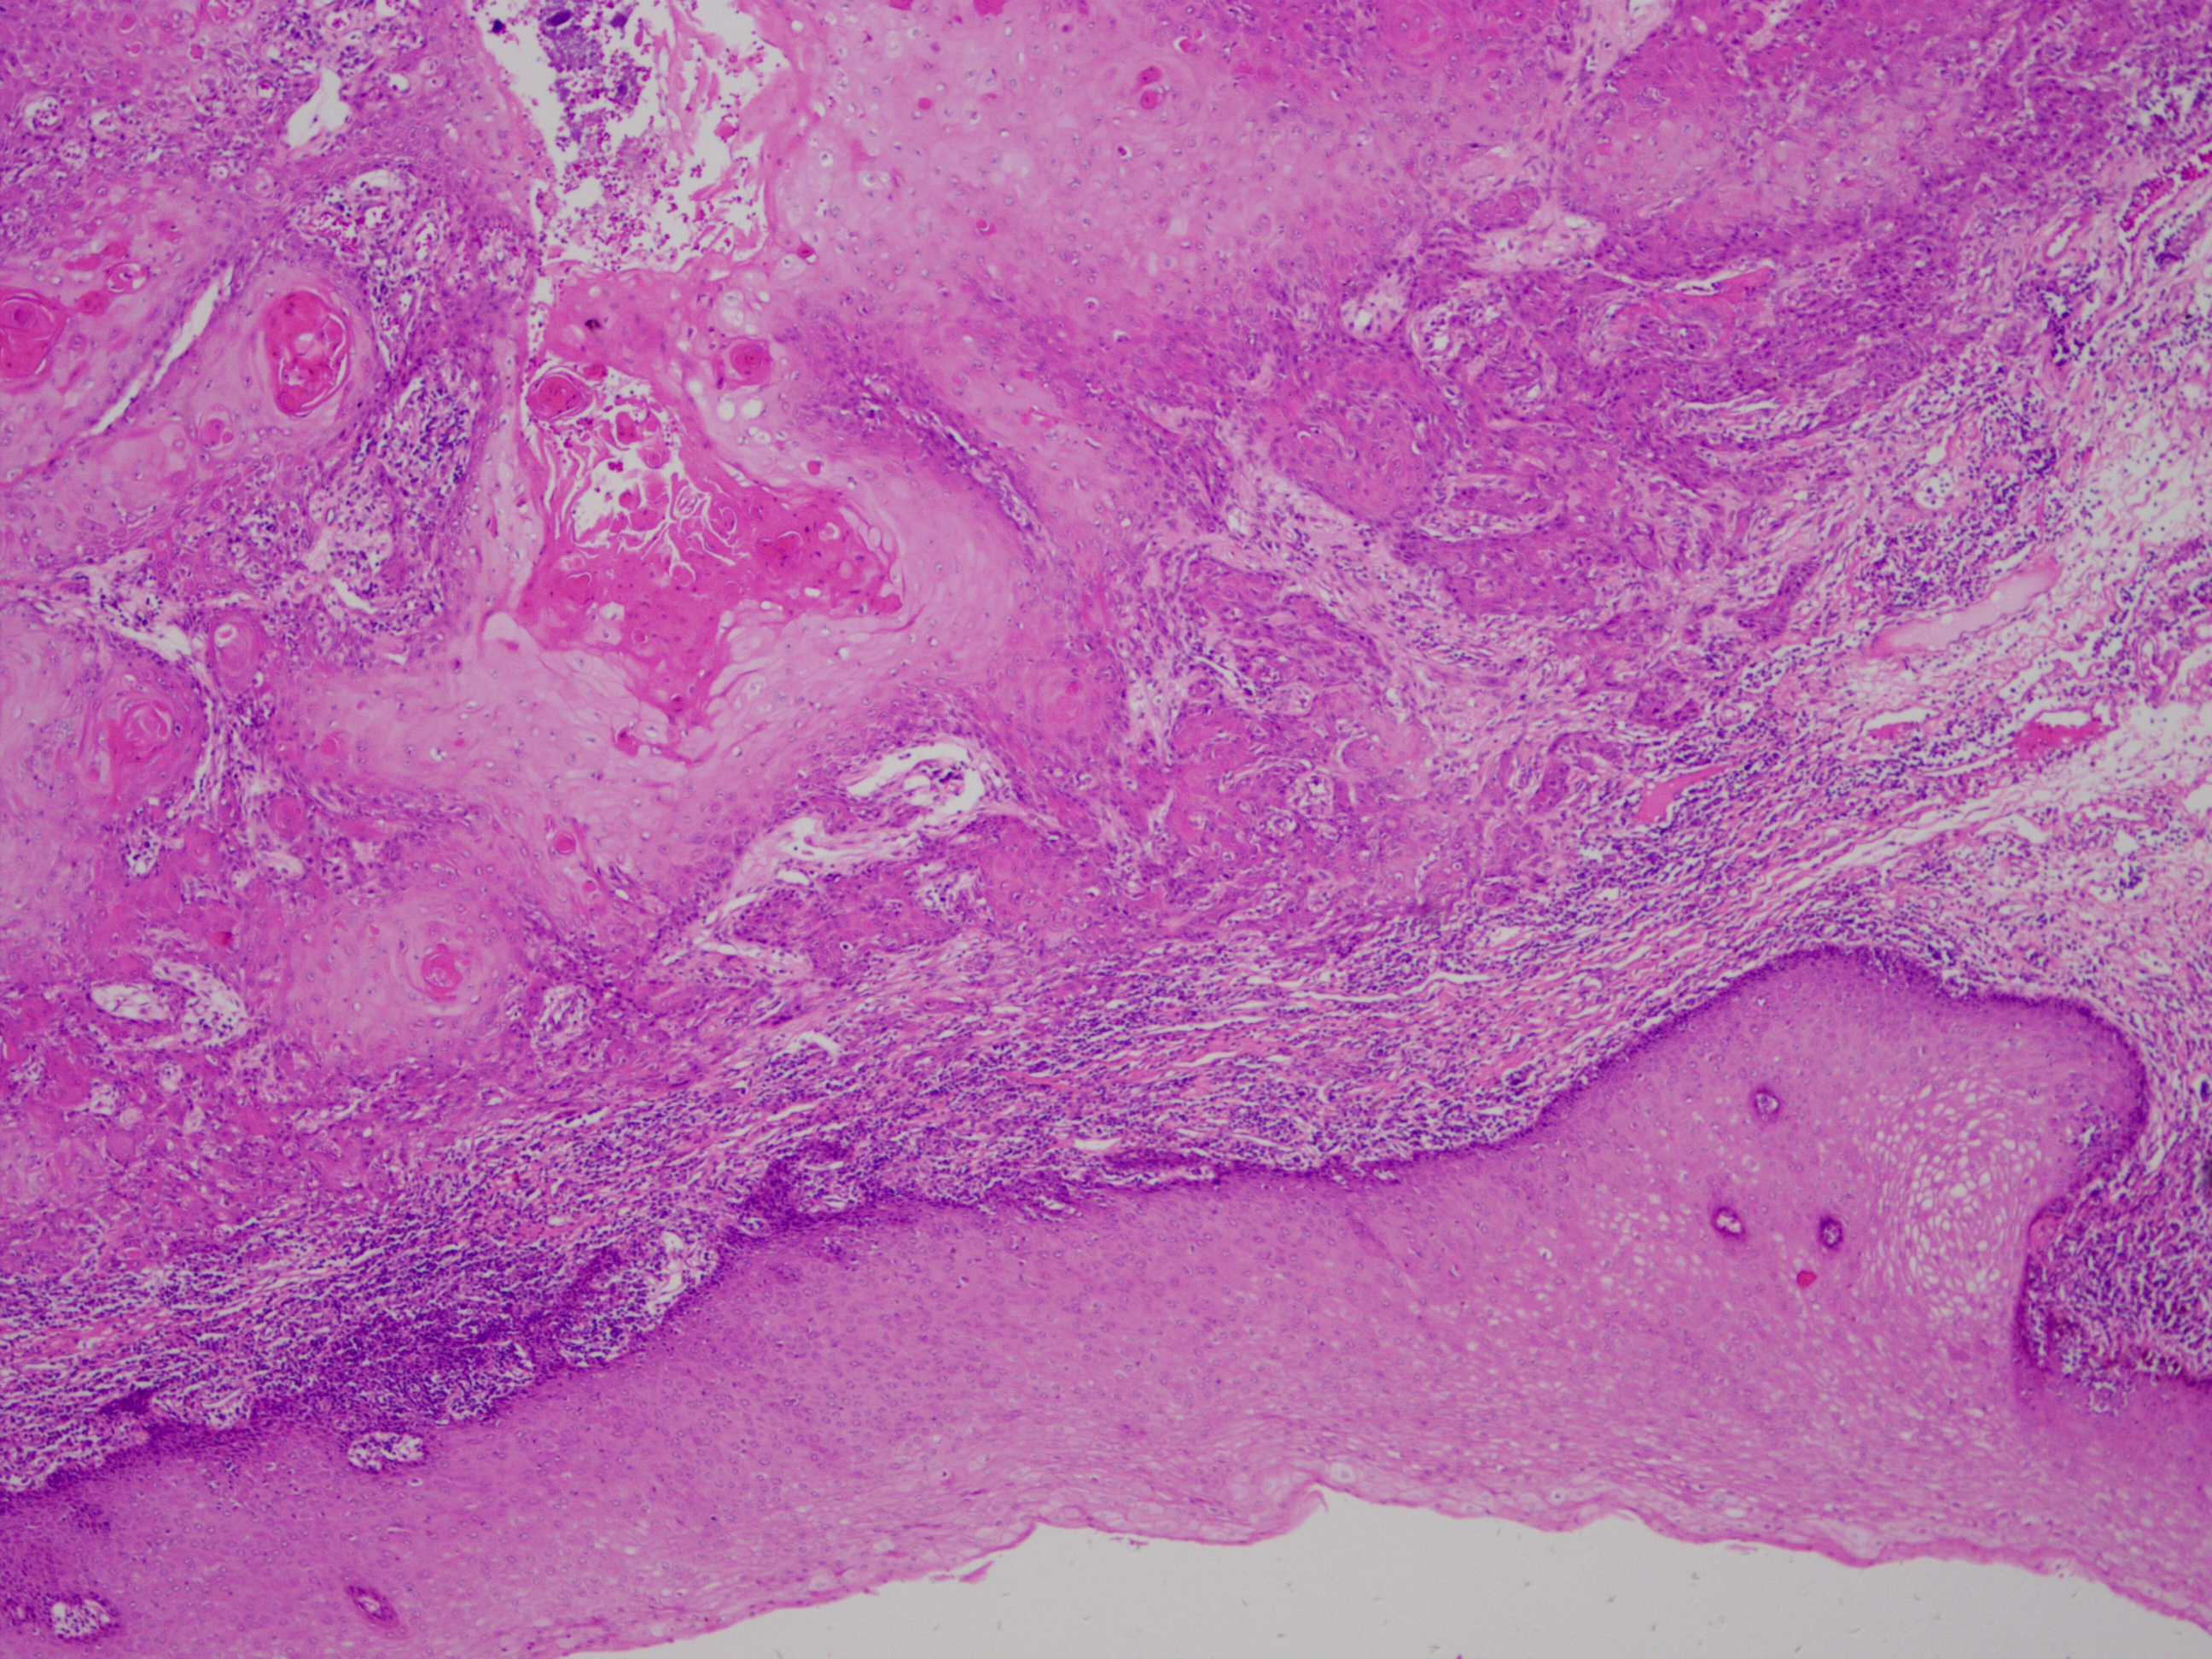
View 1: 4× objective.
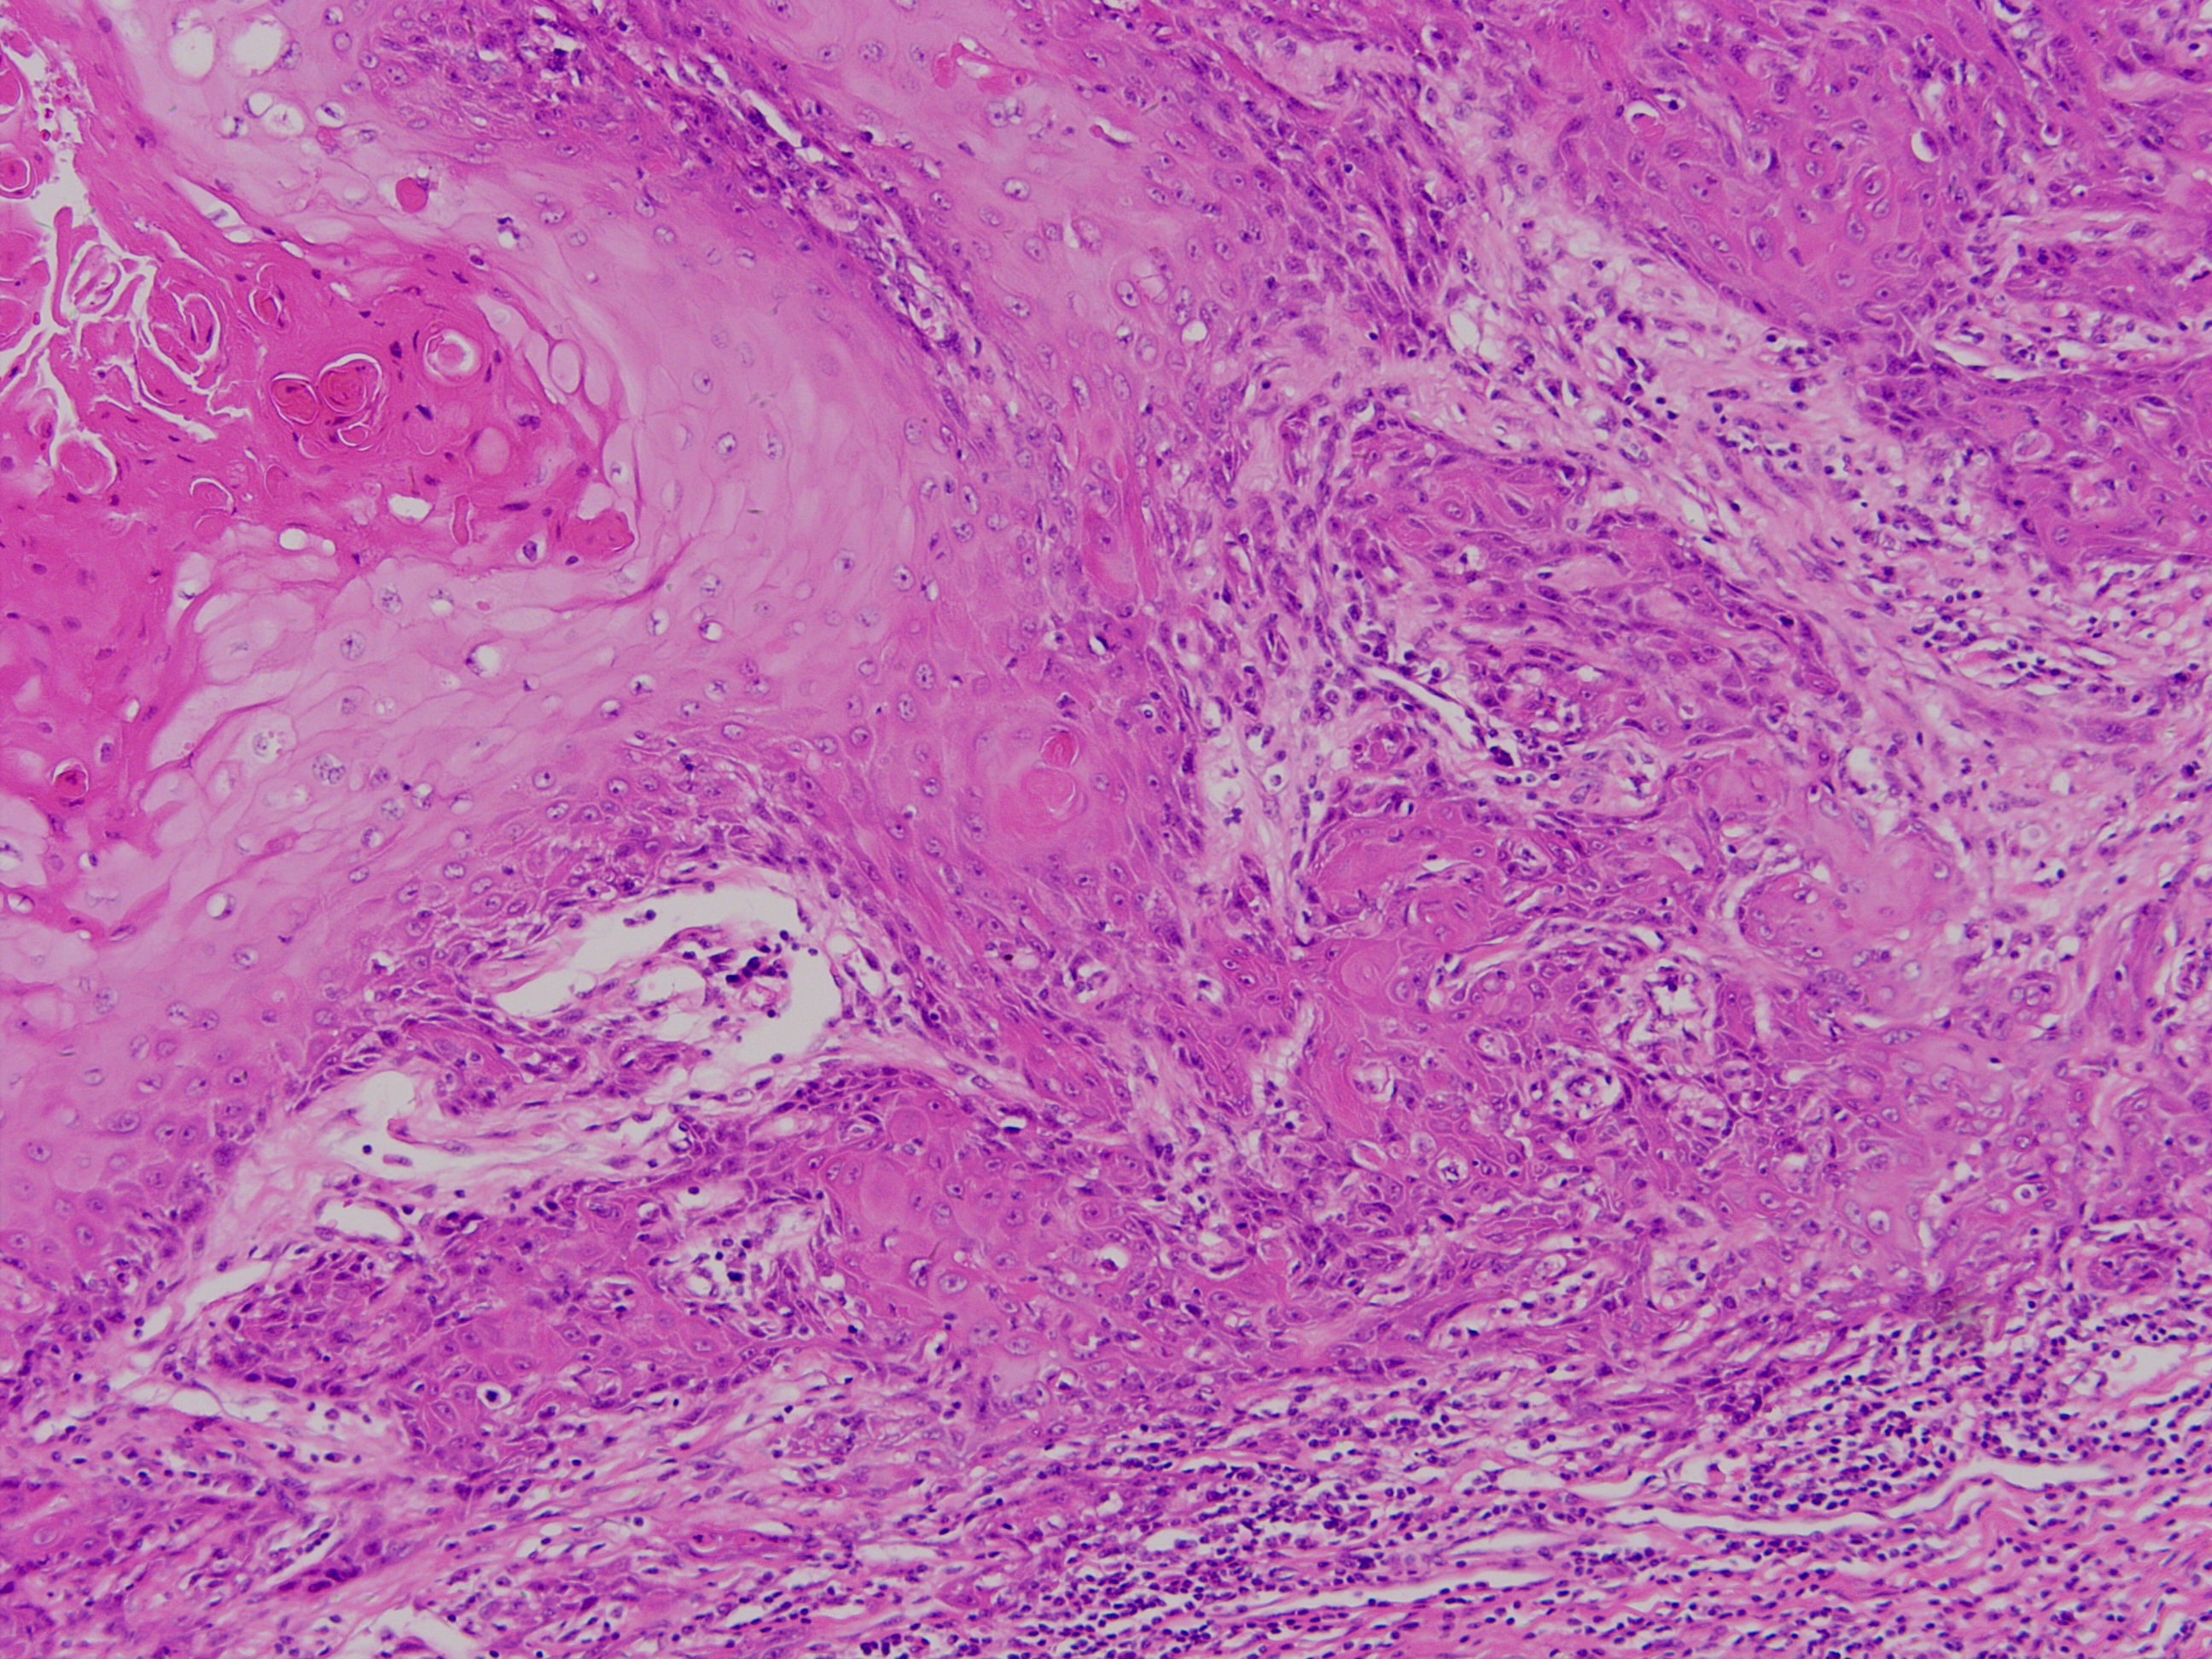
View 2: 10× objective.
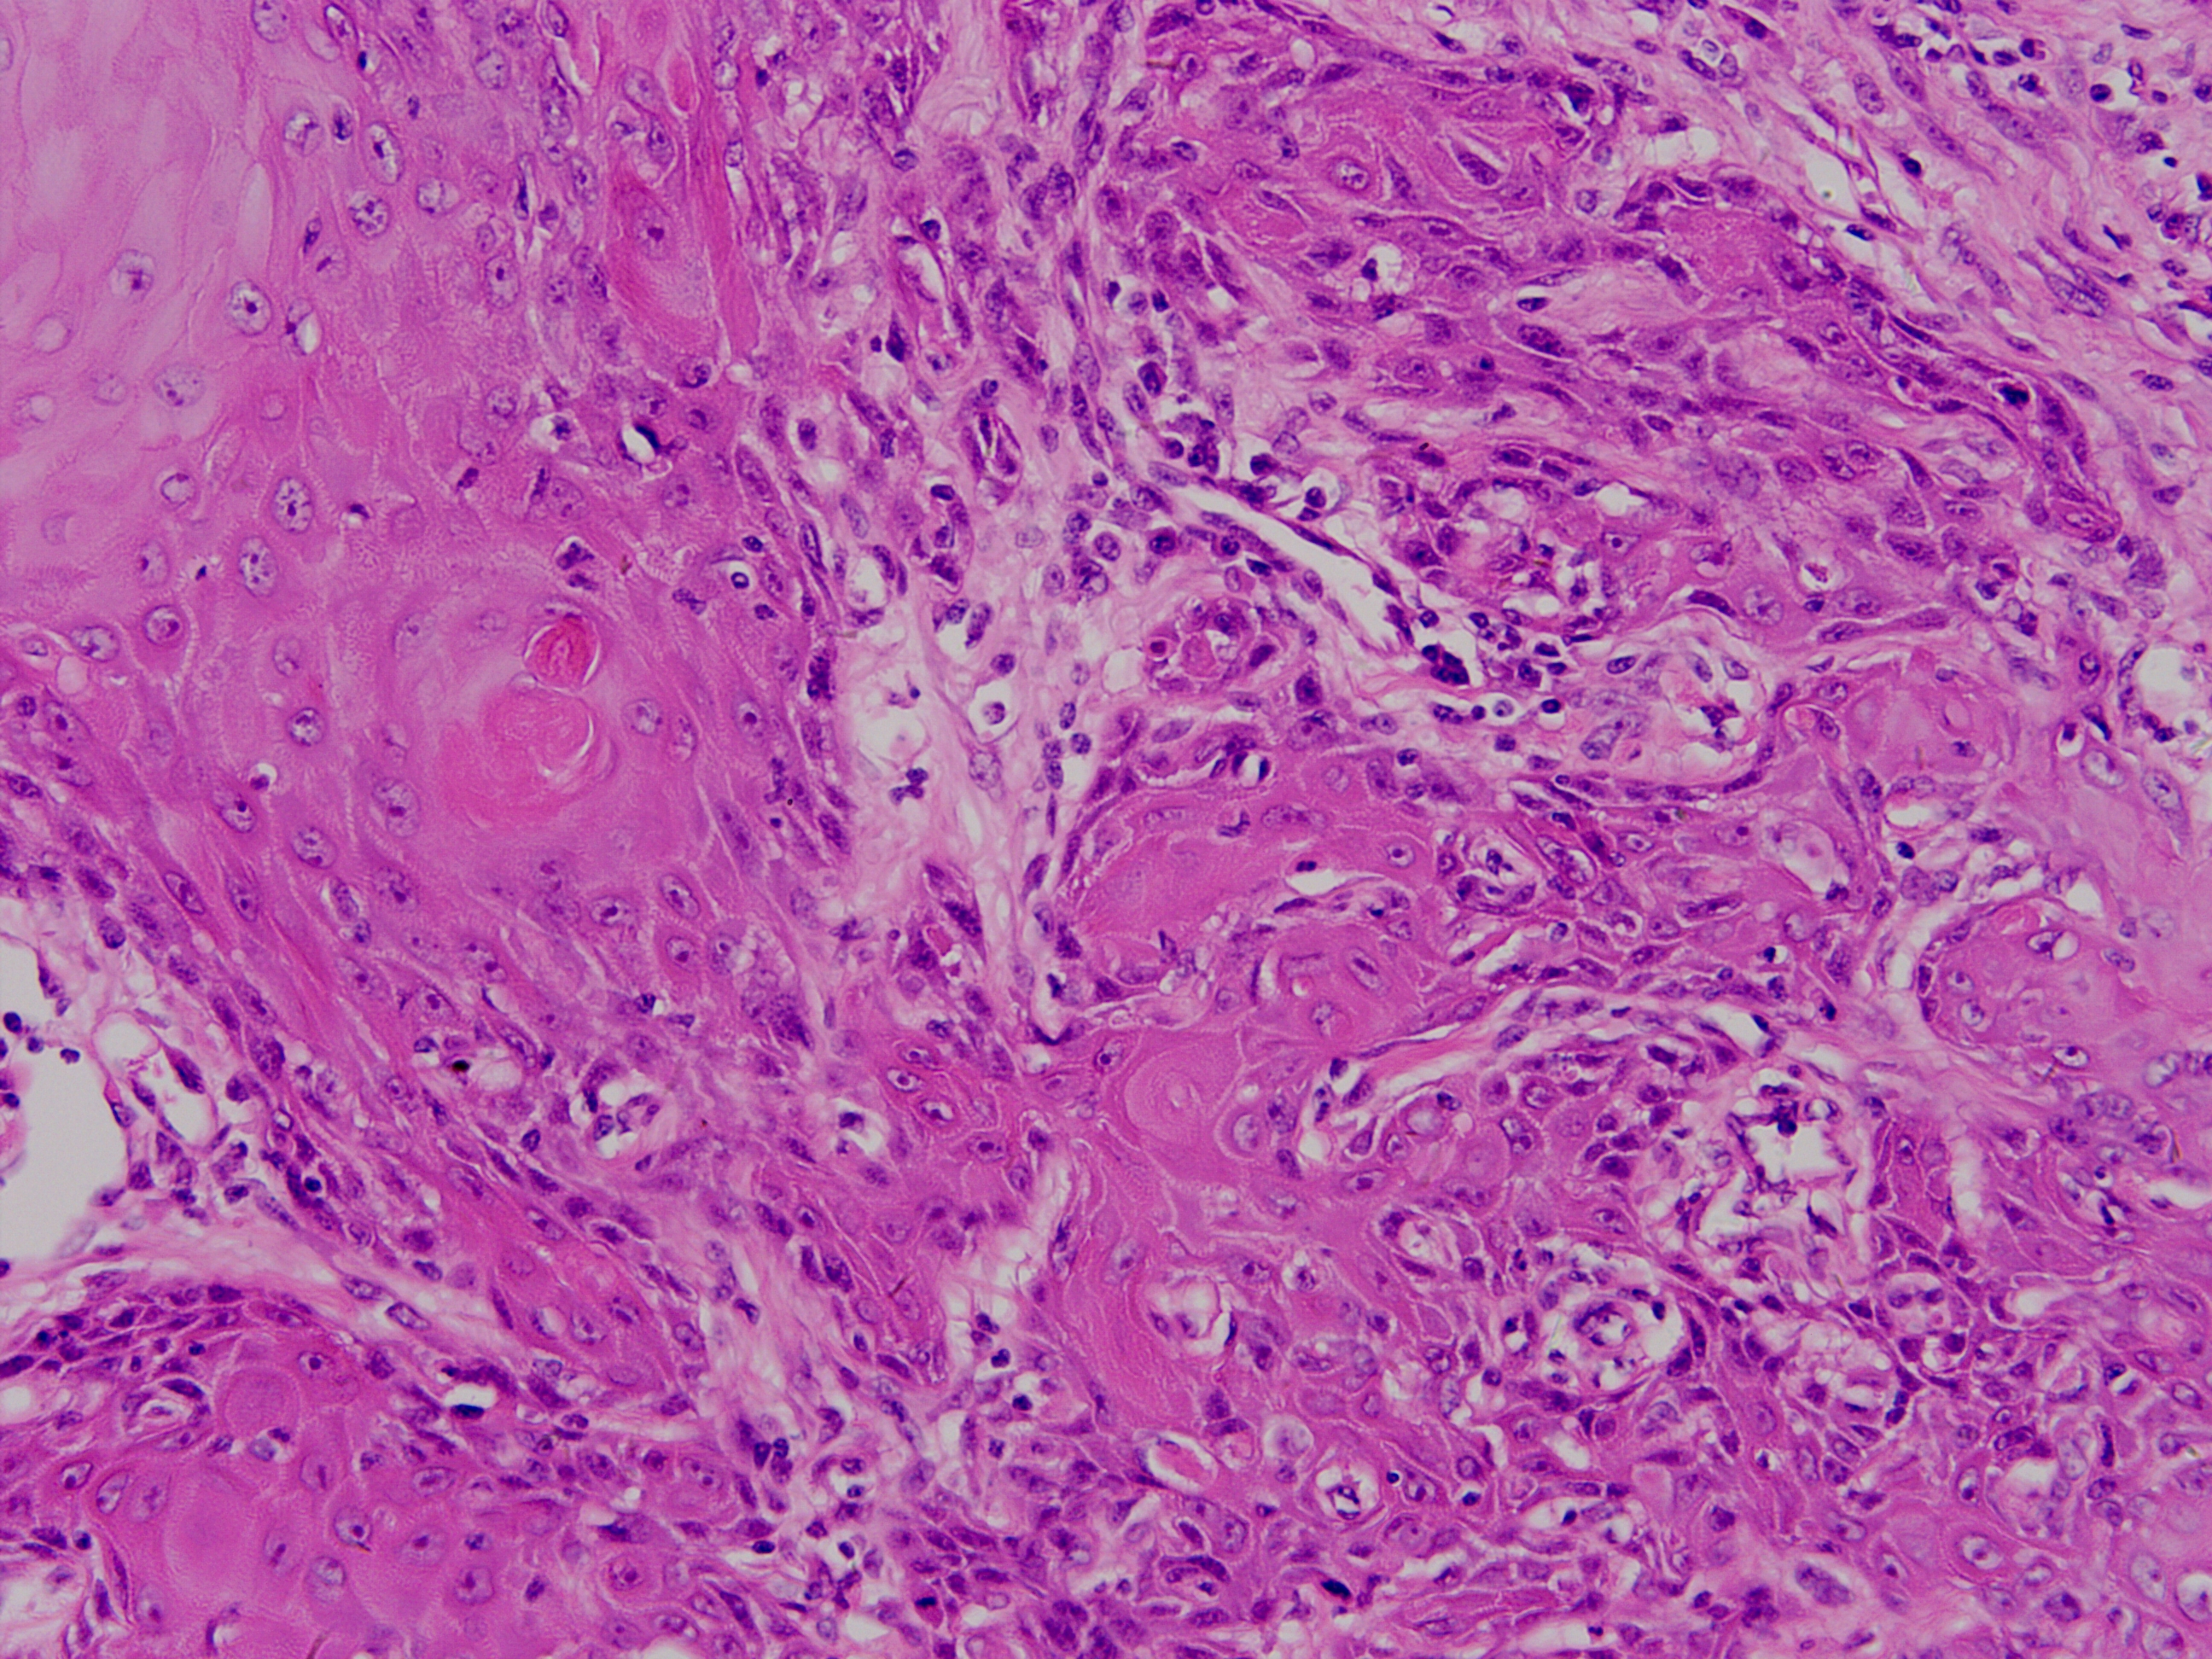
View 3: 20× objective.
Hematoxylin and eosin section from the mouth or throat, with the lesion photographed through the microscope.
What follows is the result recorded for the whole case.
{"diagnosis": "squamous cell carcinoma", "differentiation": "moderately differentiated"}